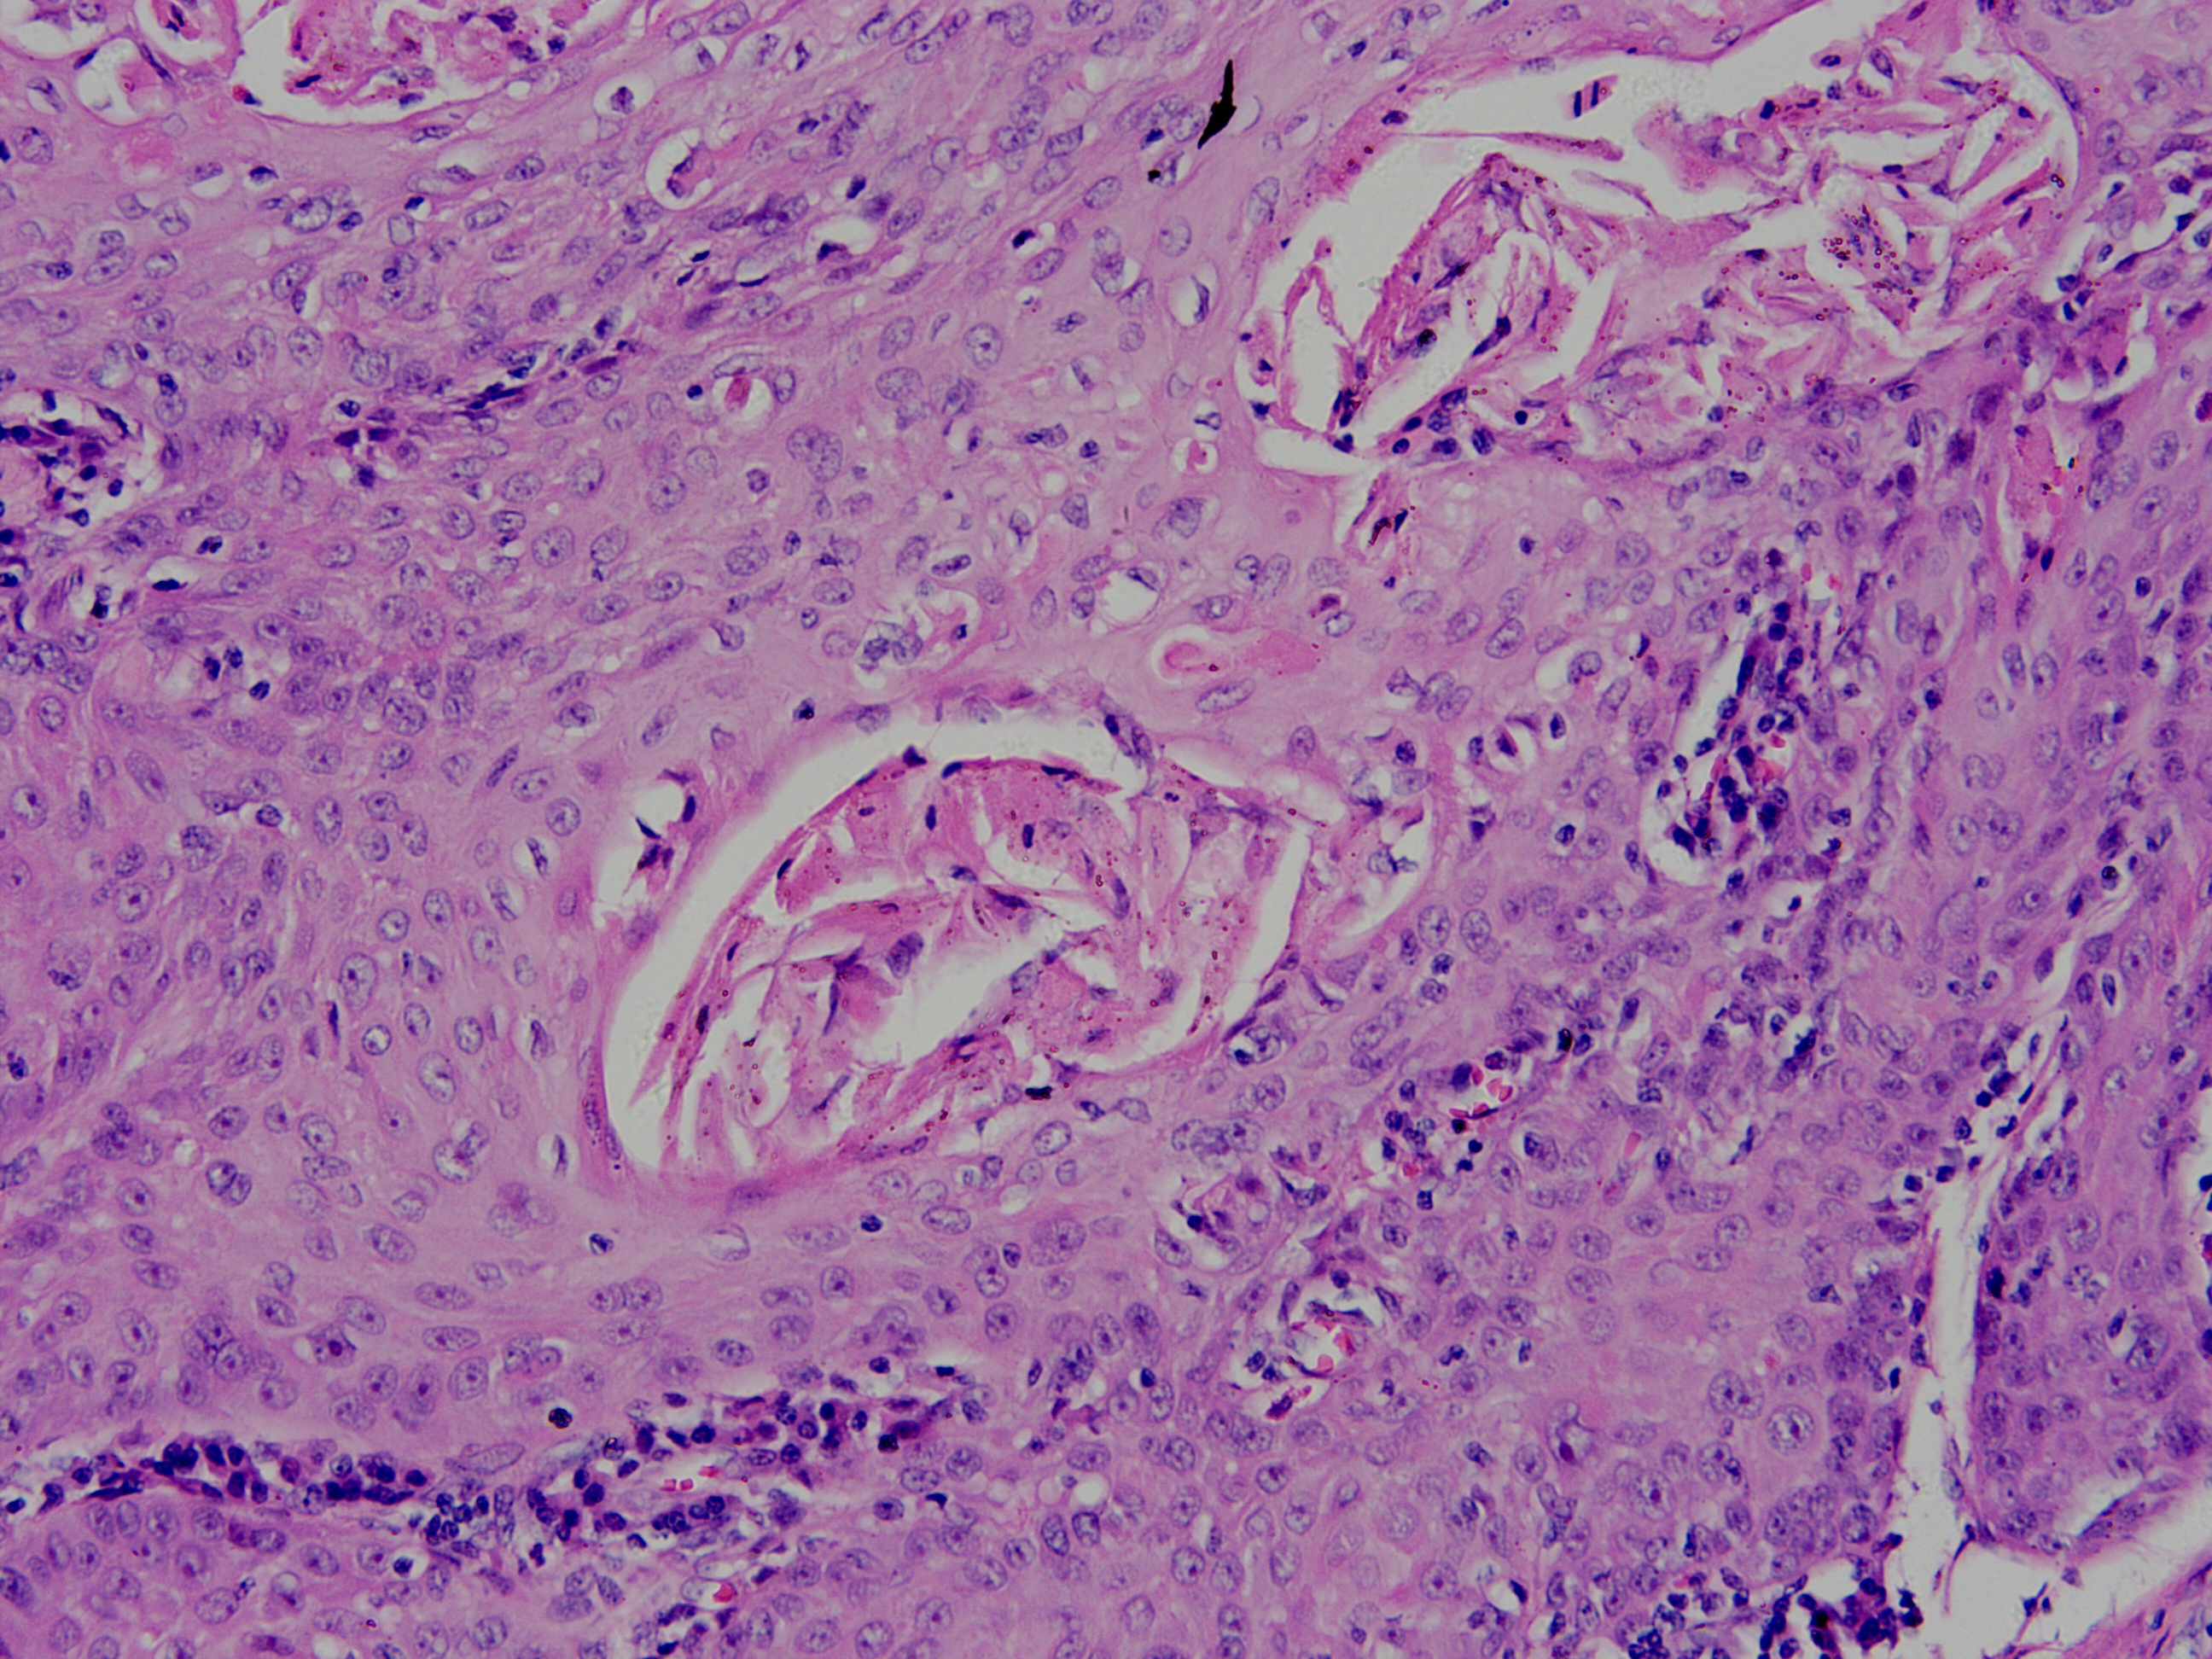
(H&E, 20× objective)
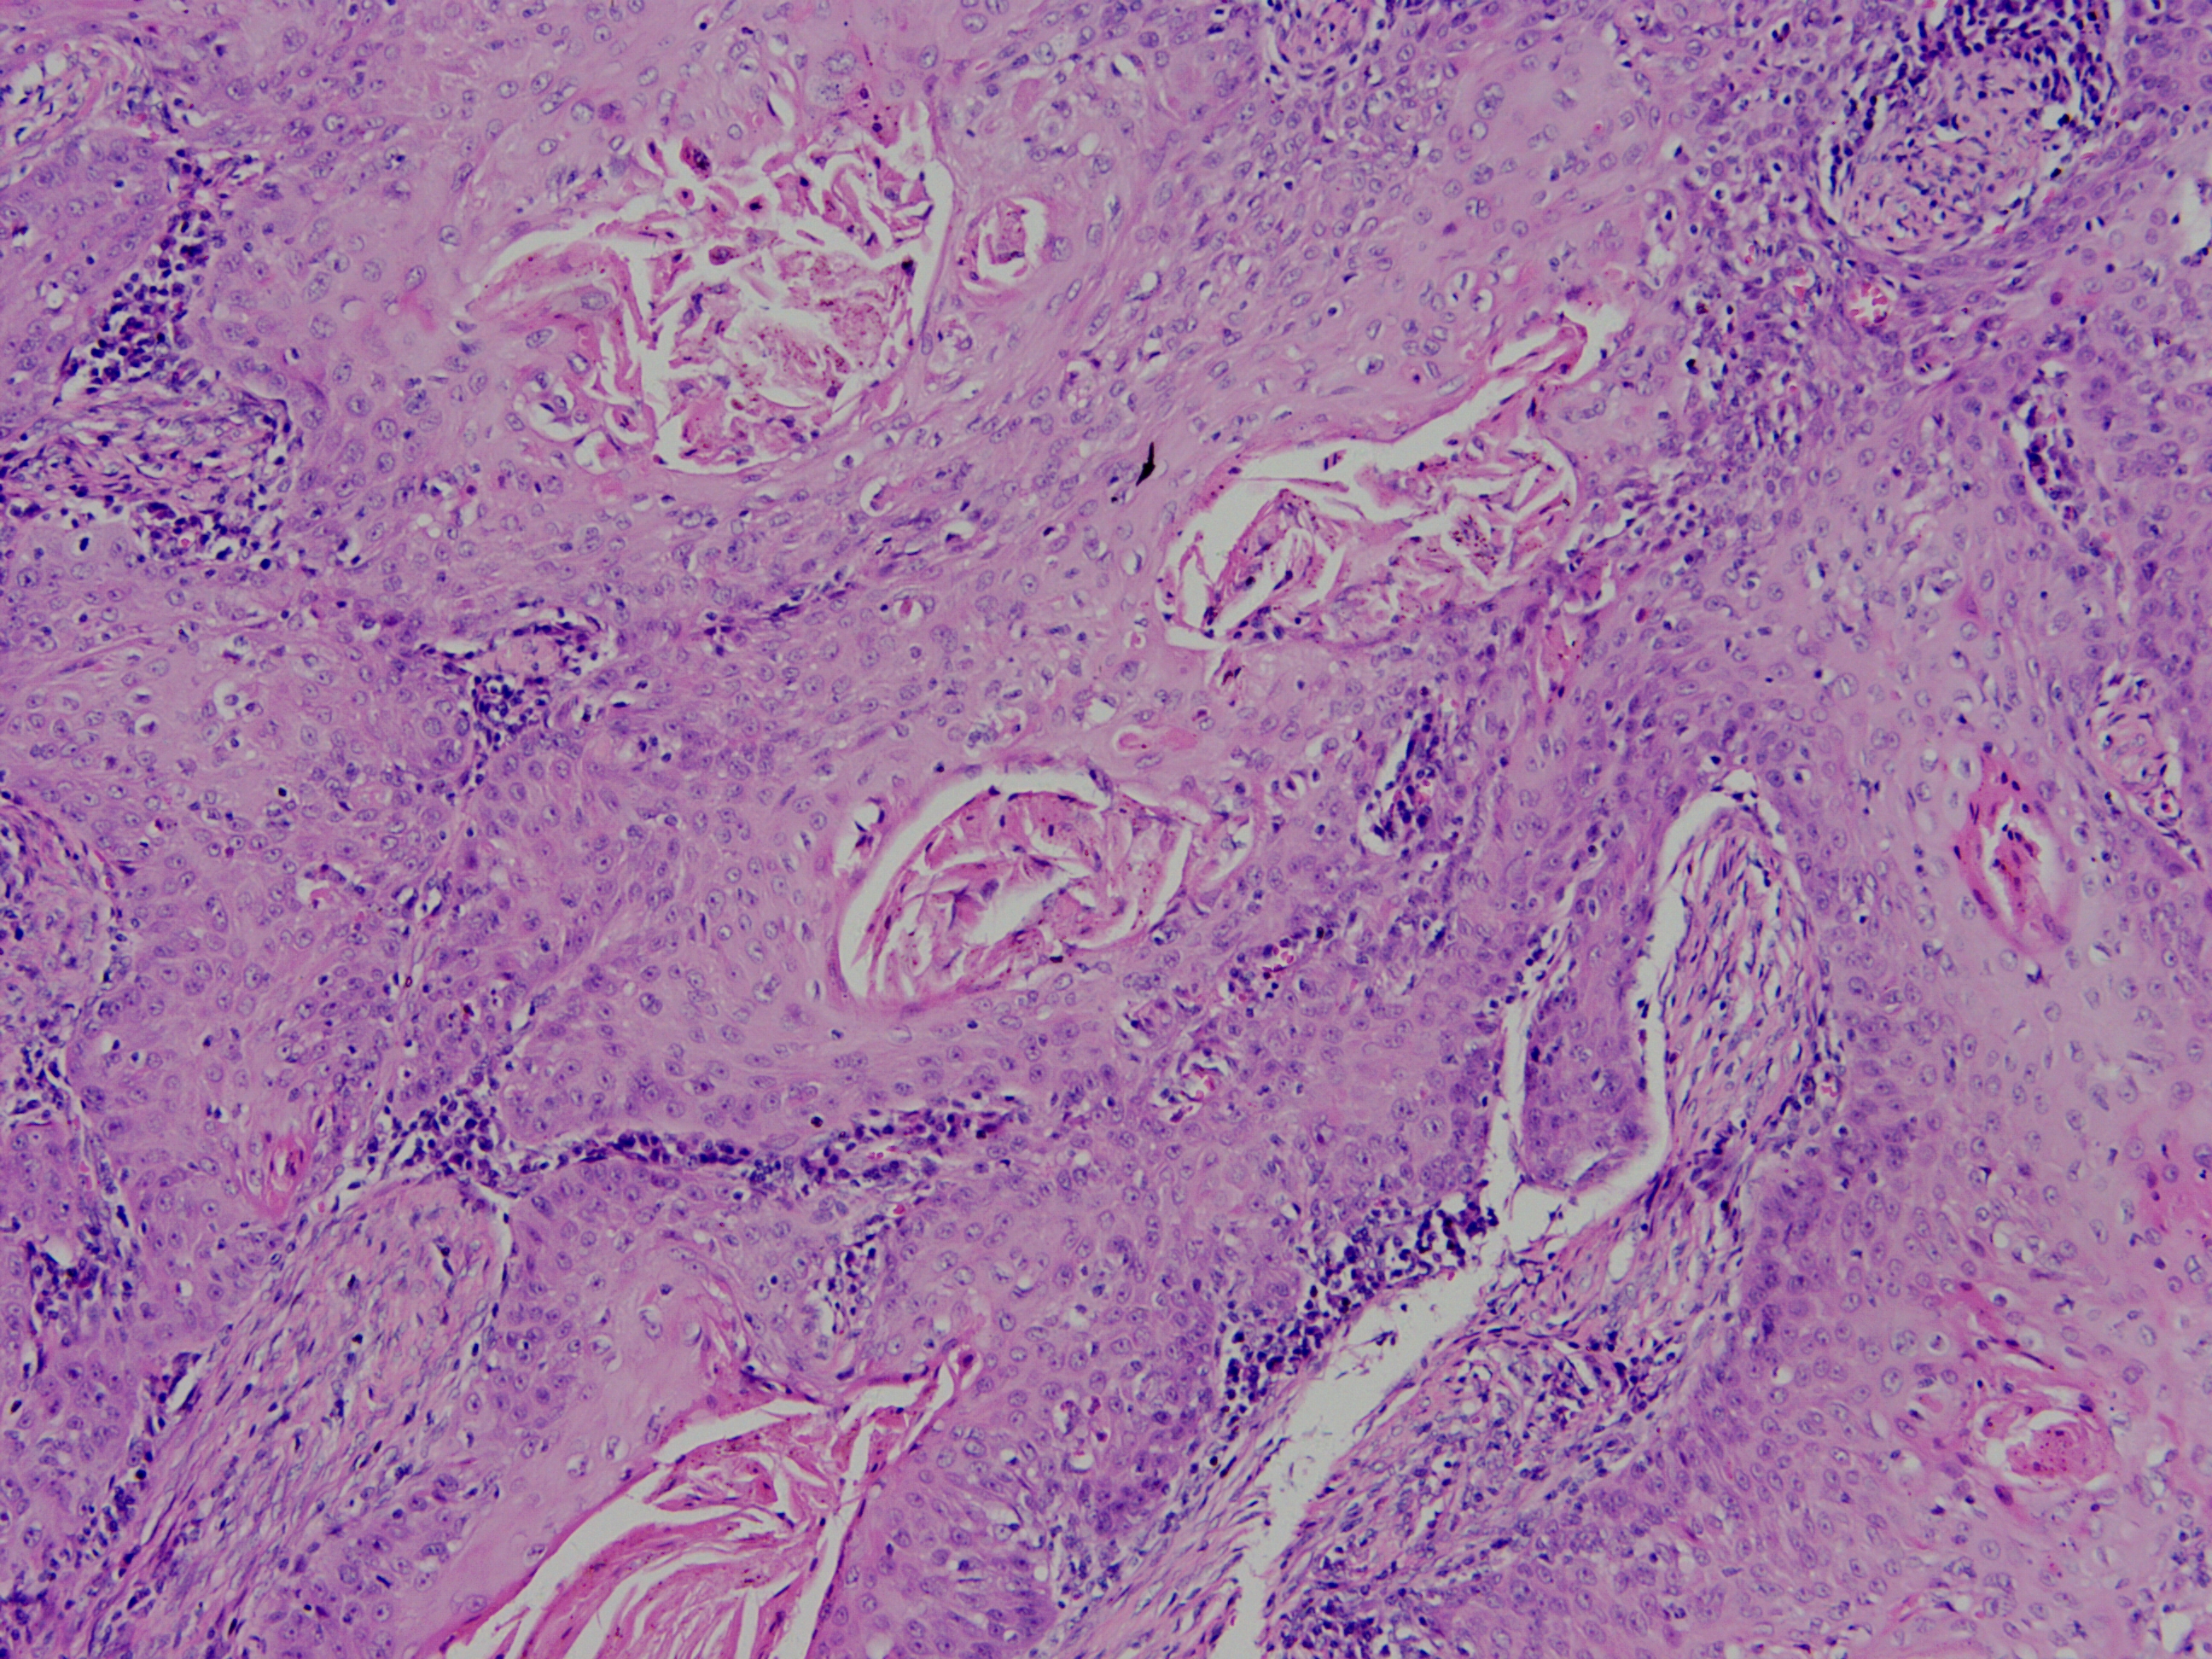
(H&E, 10× objective)
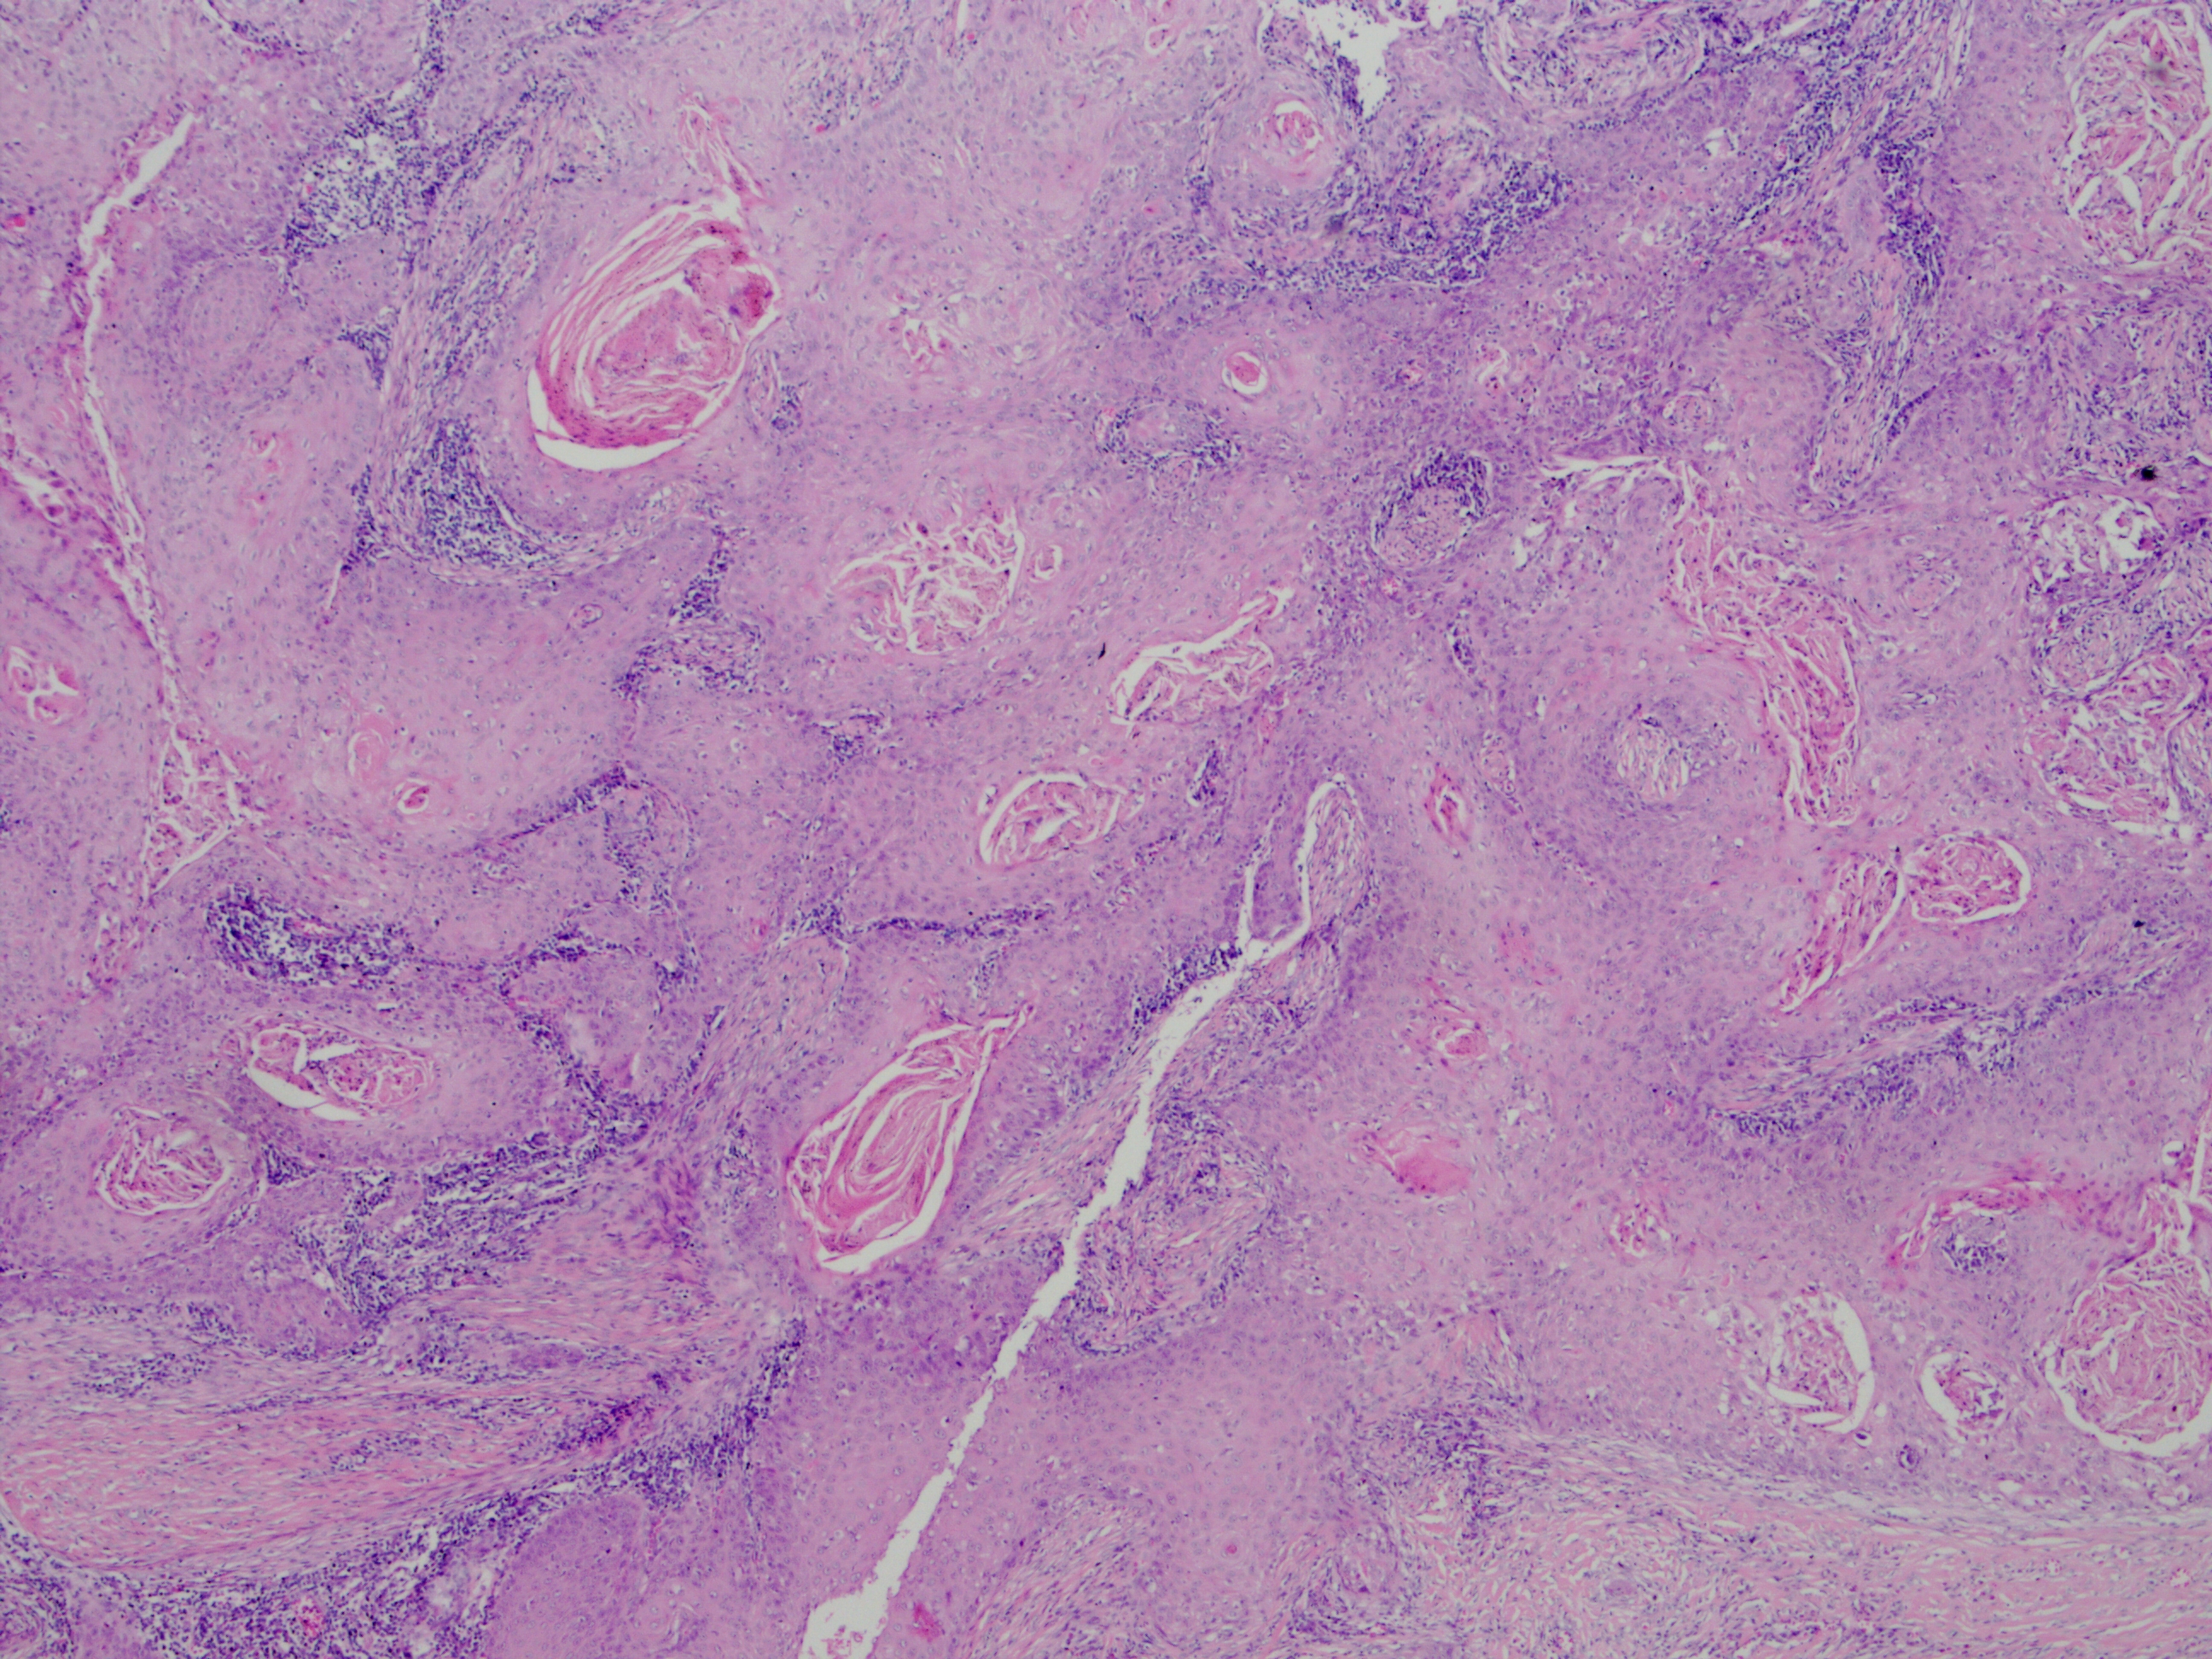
(H&E, 4× objective)
H&E section from the gingiva or jaw showing the central part of the tumor.
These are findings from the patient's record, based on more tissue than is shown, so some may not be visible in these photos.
The diagnosis is squamous cell carcinoma, well differentiated. There is no record of vascular invasion, perineural invasion (PNI) or regional lymph node metastasis. The surgical margin was recorded as negative.